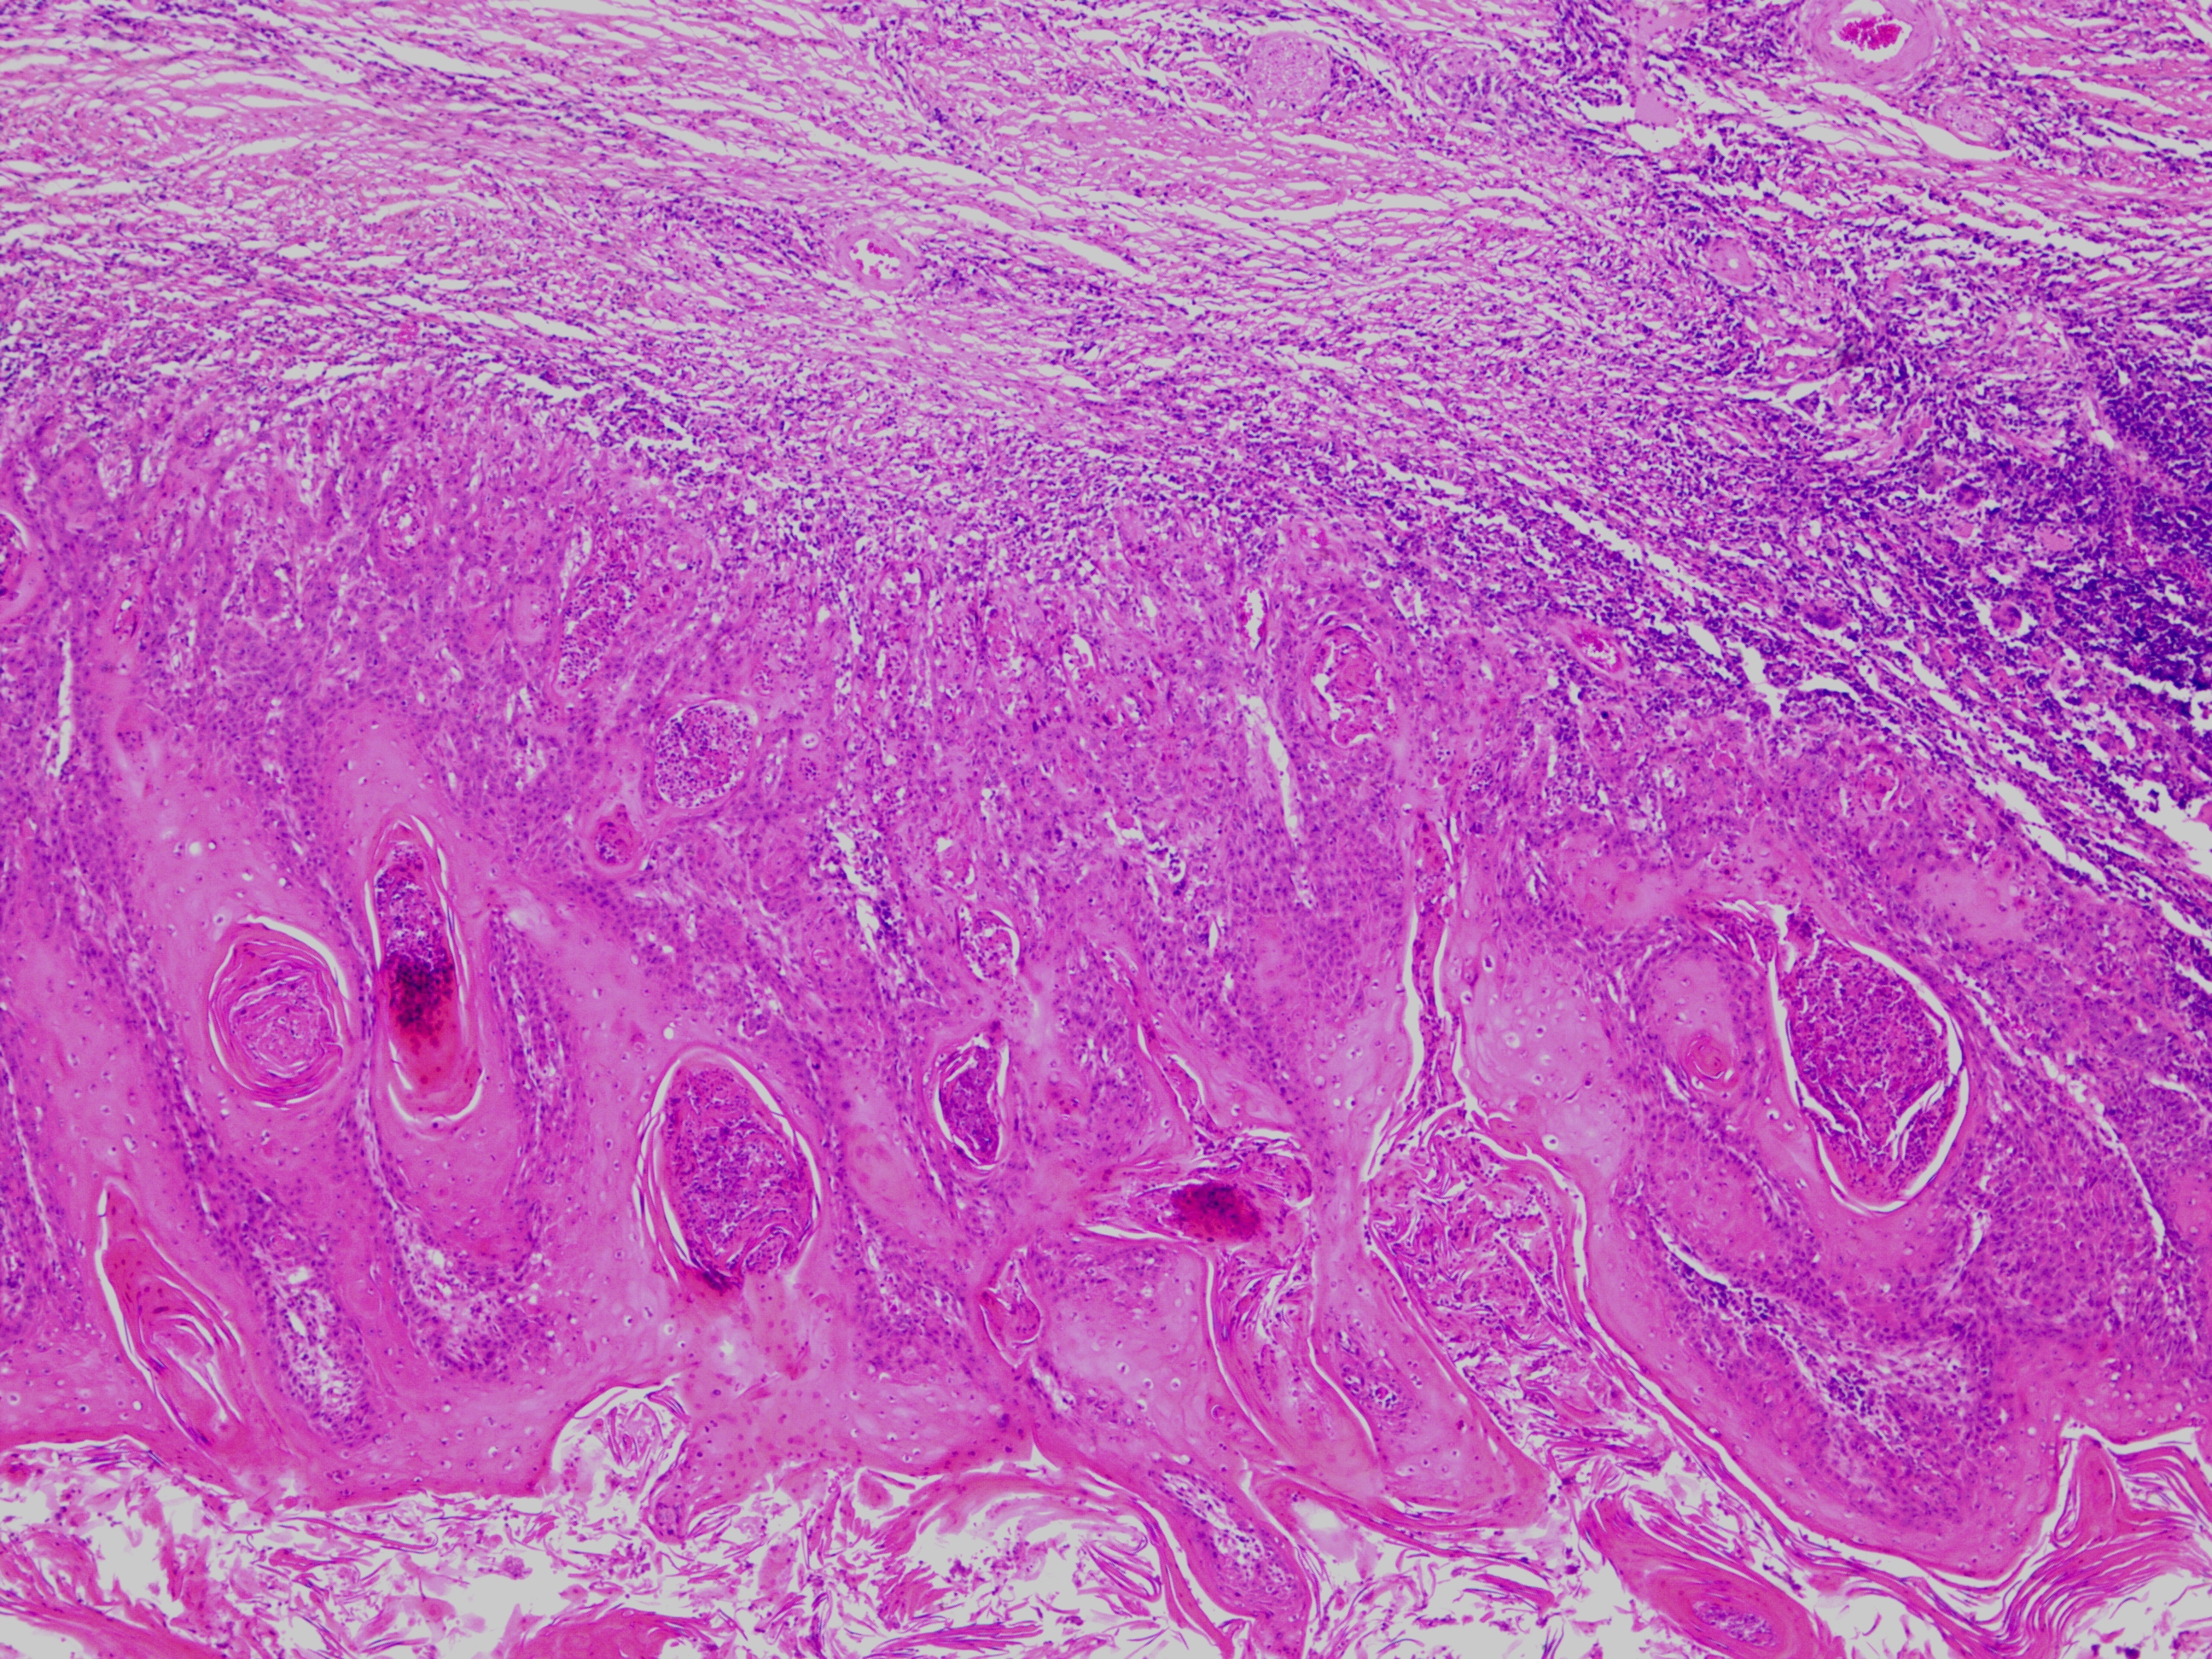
Image 1: H&E stain, ×40.
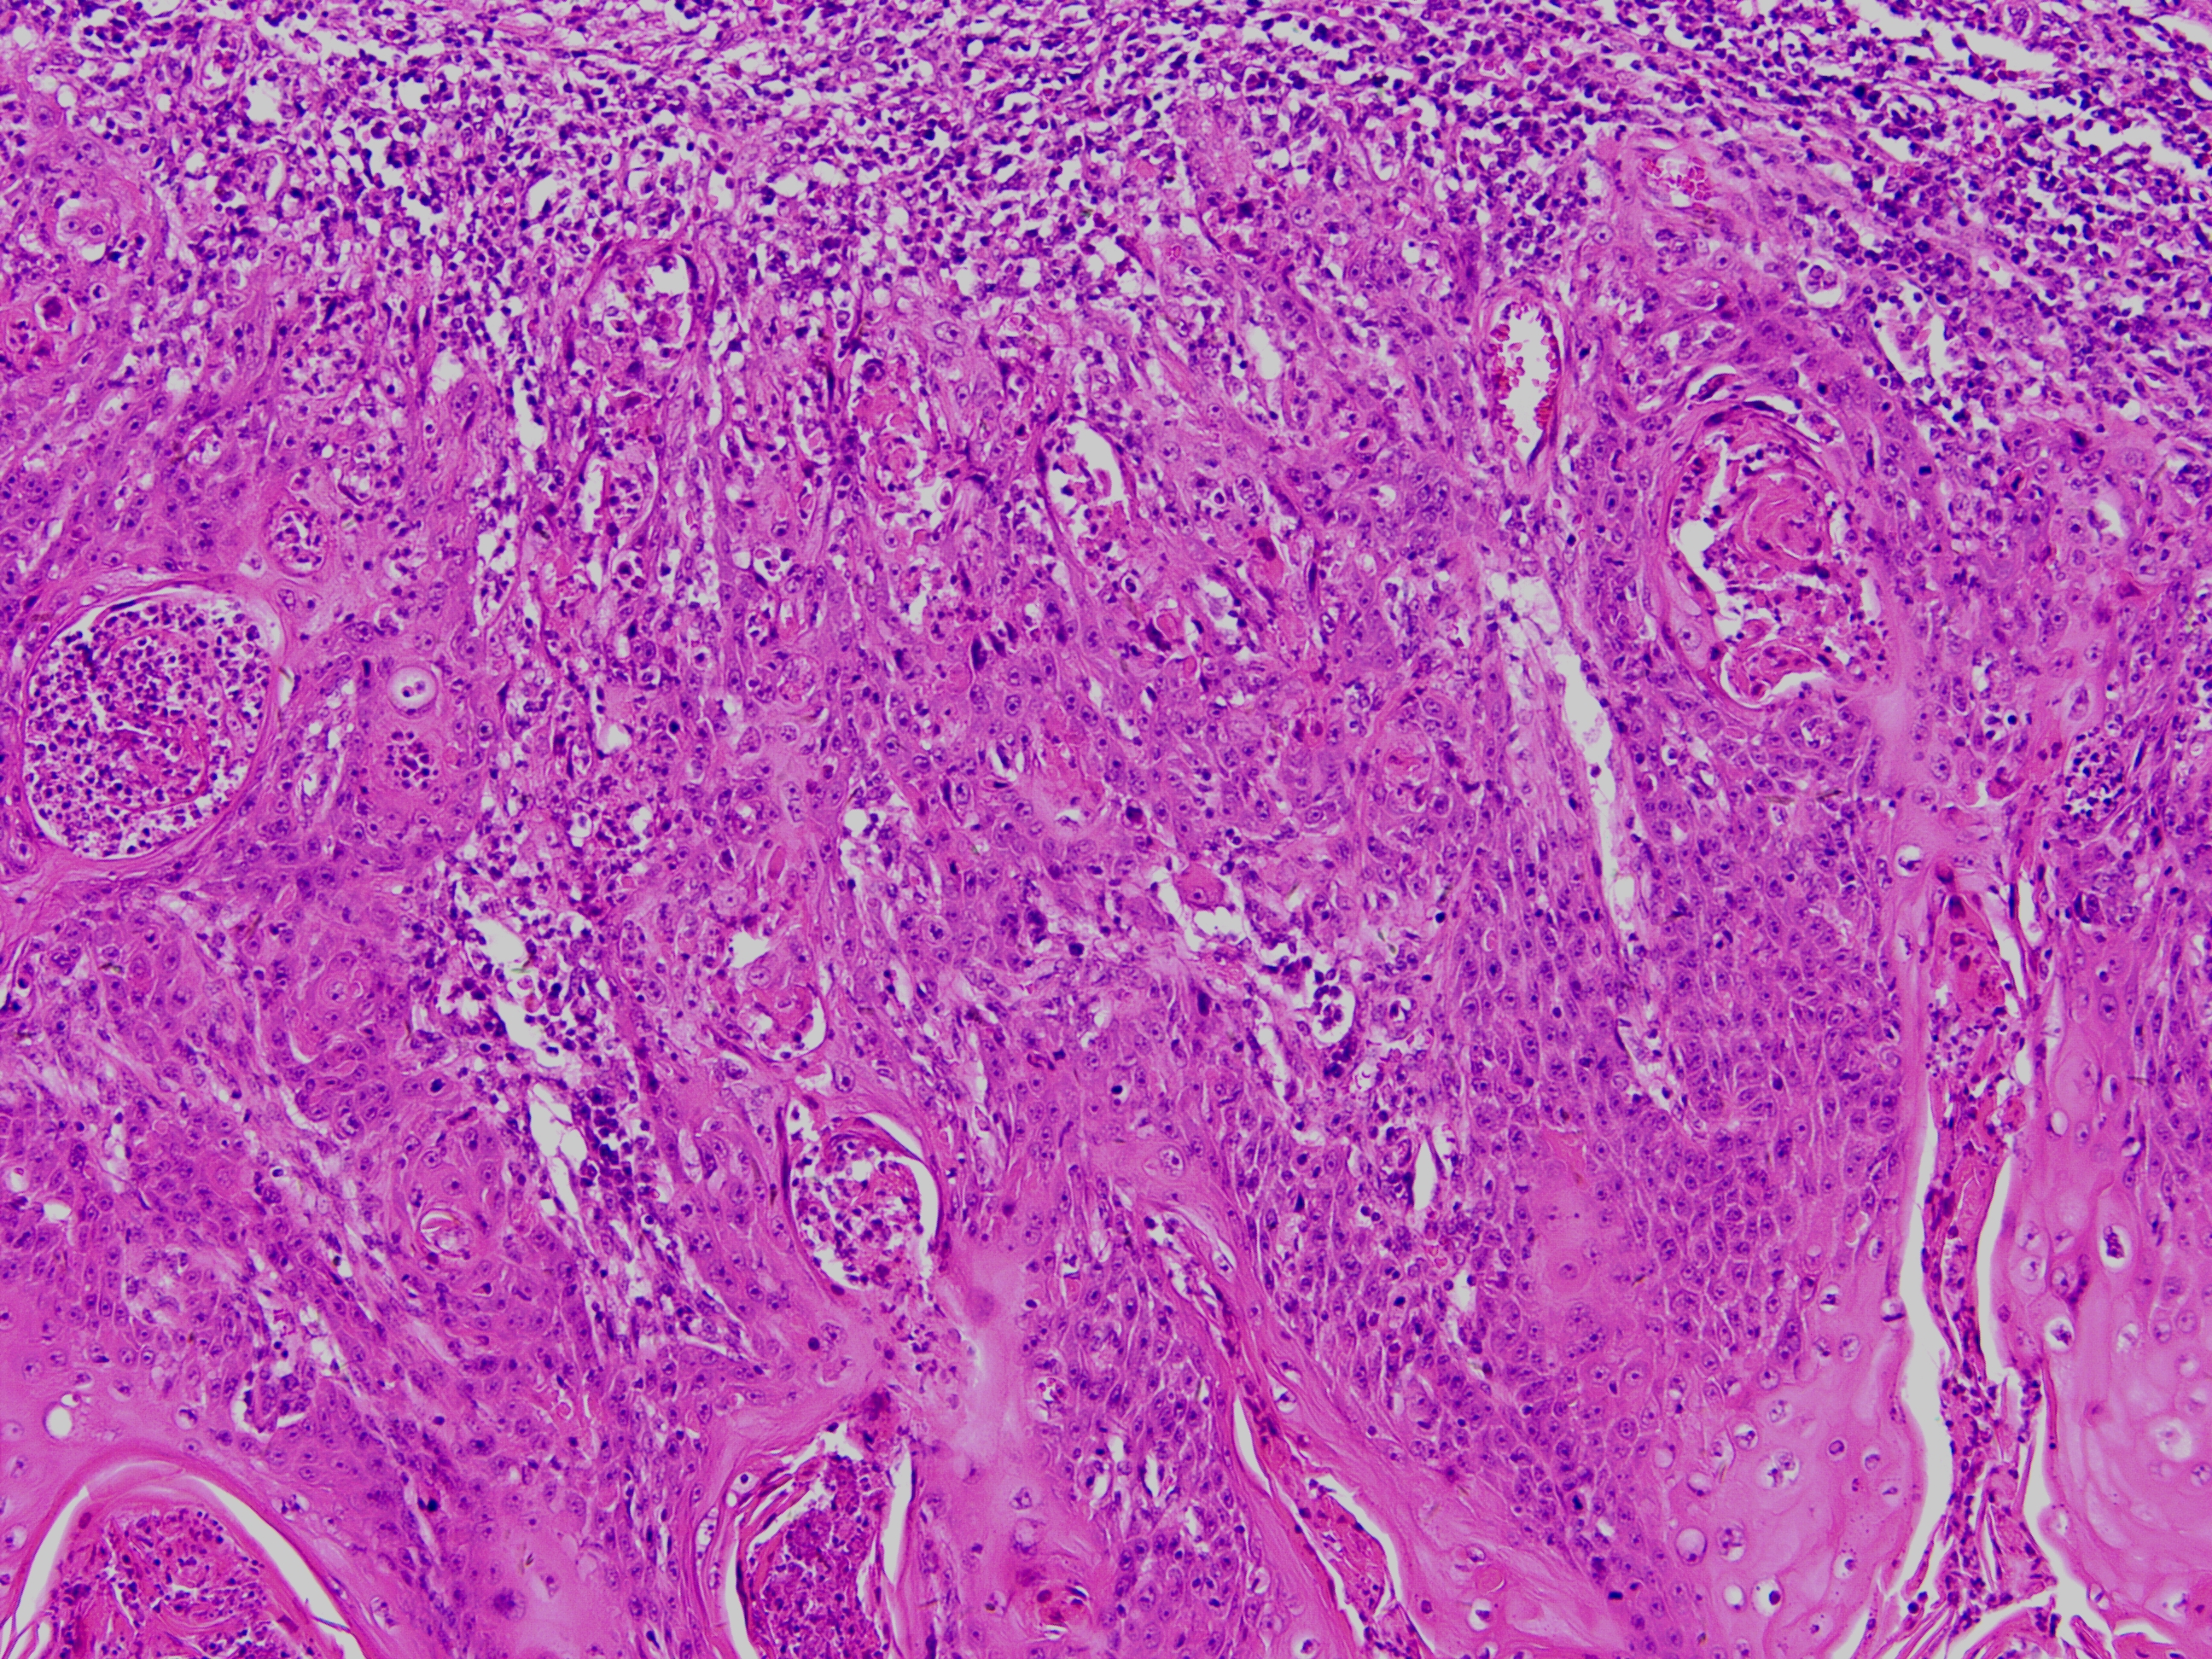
Image 2: H&E stain, ×100.
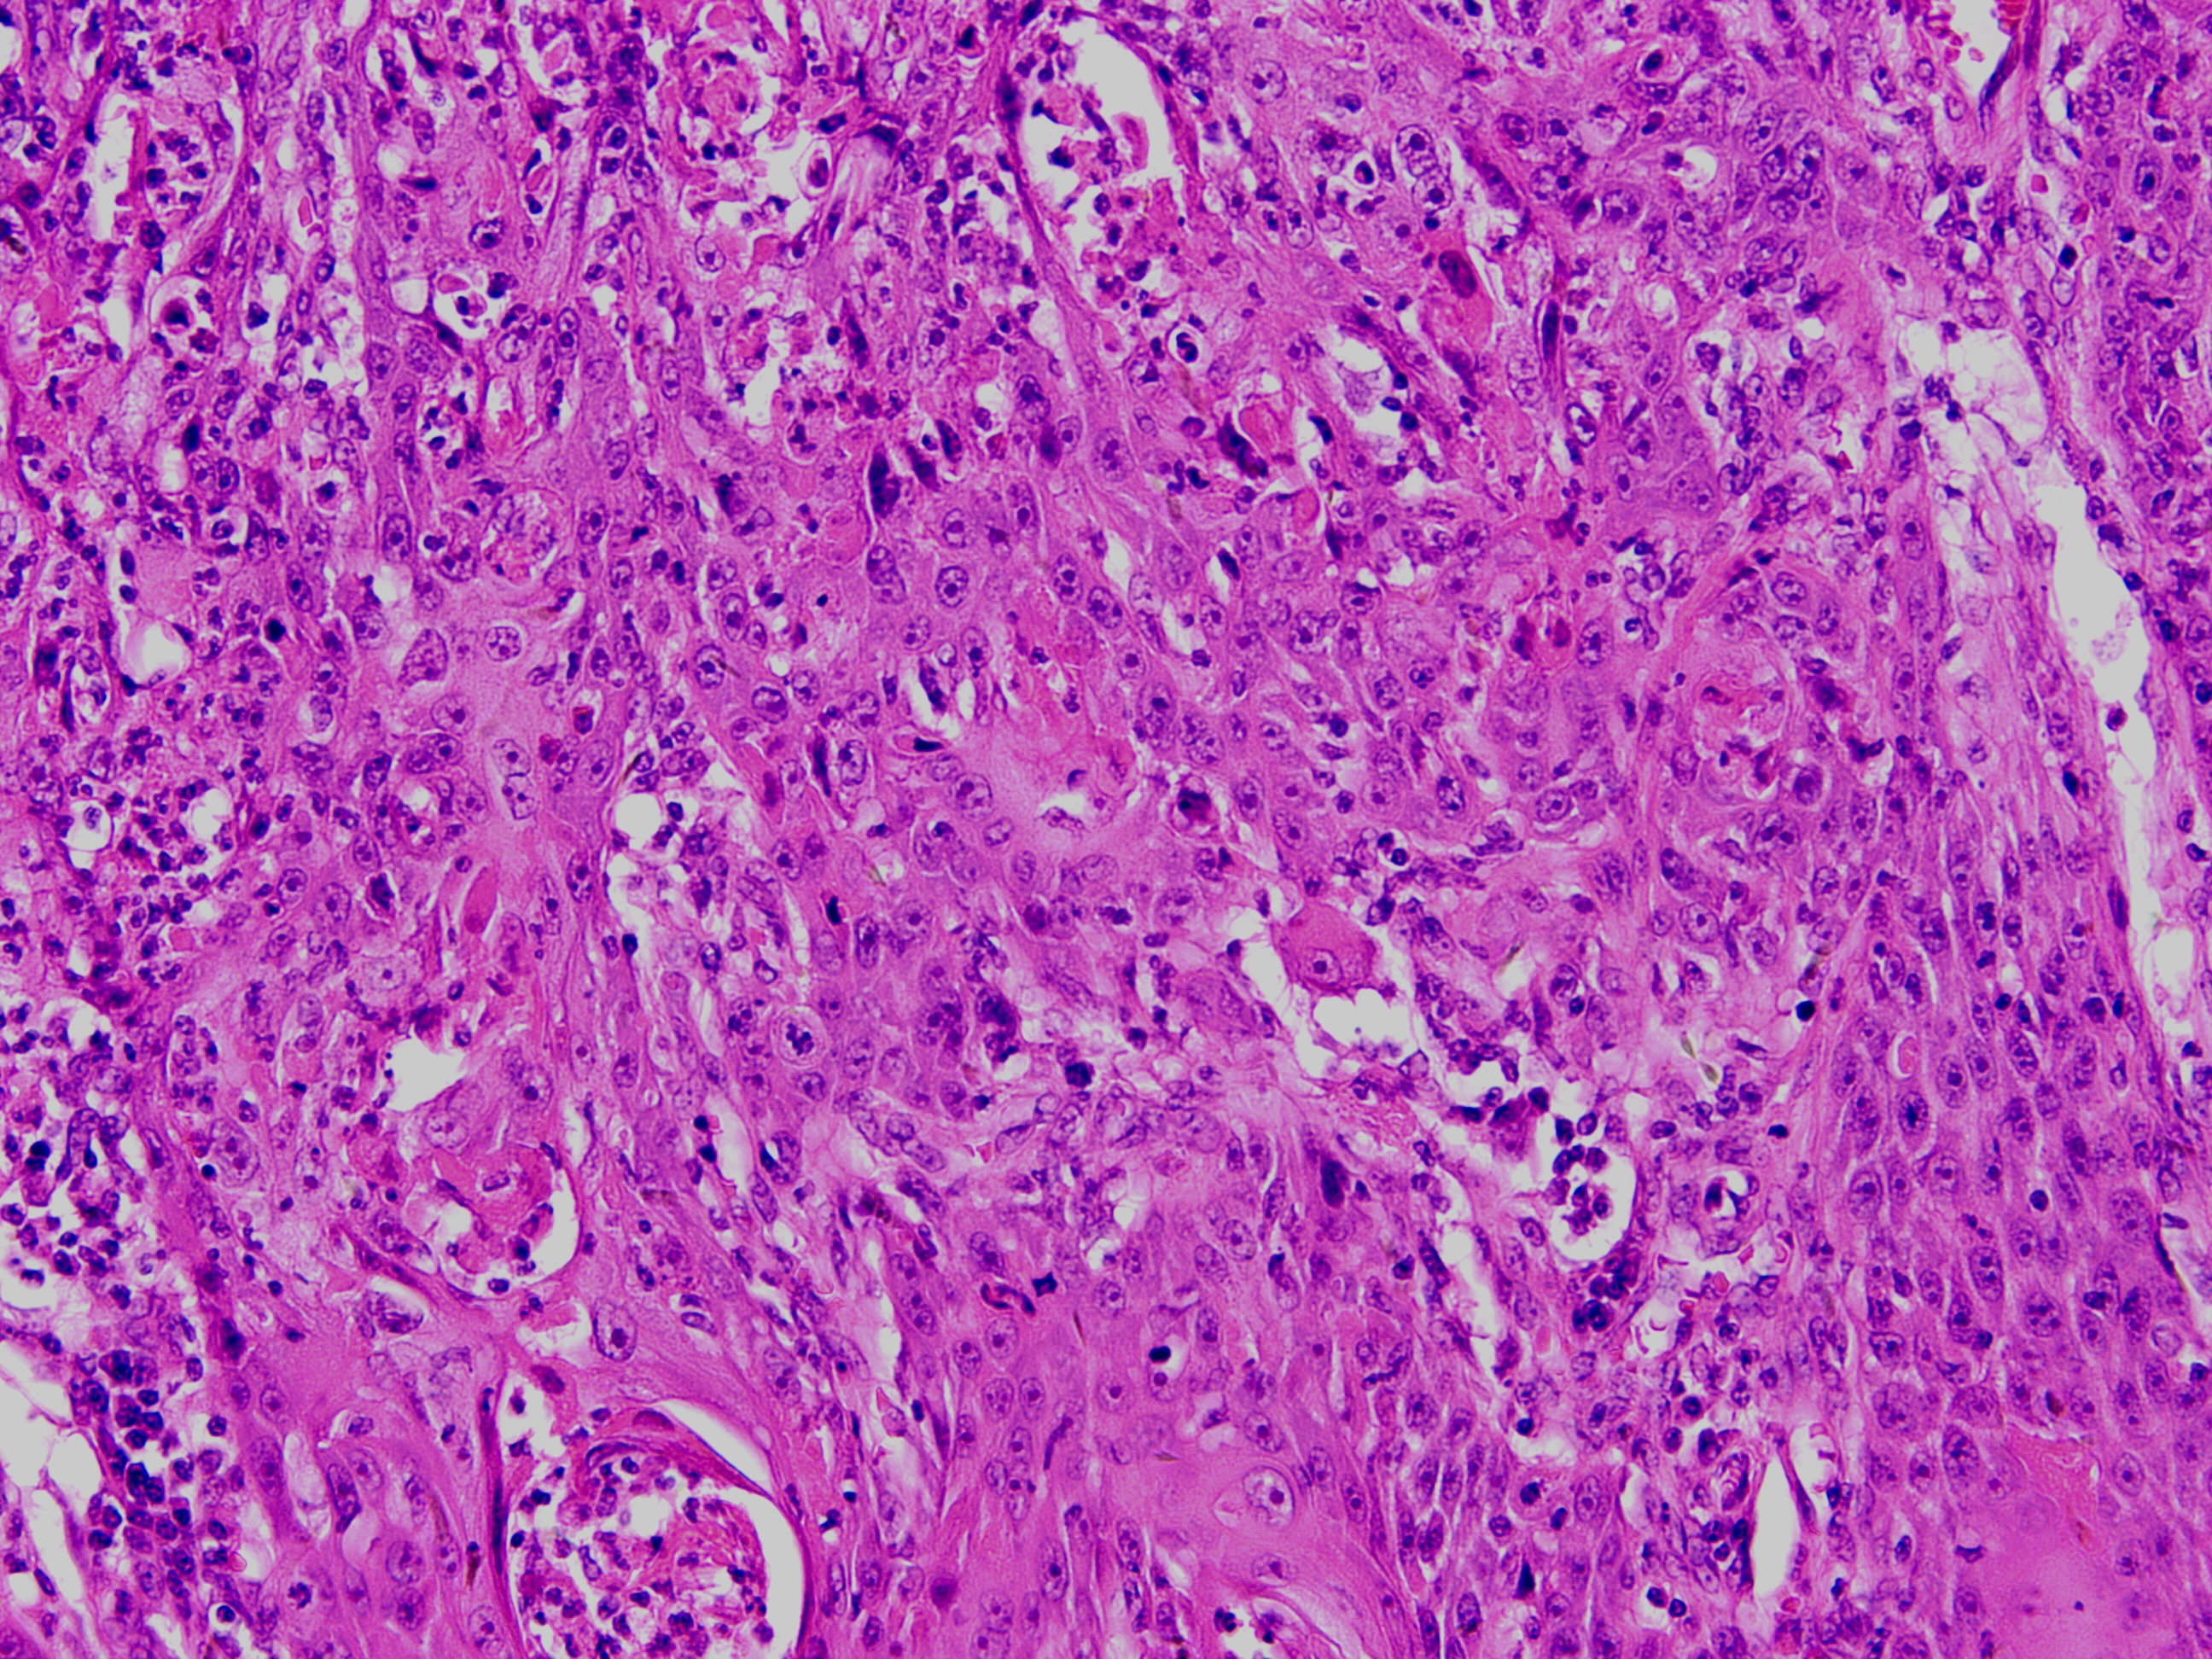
Image 3: H&E stain, ×200.
Histology of a lesion of the gingiva or jaw (H&E). The pathologist photographed the core of the tumor.
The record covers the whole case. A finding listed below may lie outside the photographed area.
Diagnosis: squamous cell carcinoma
Tumor differentiation: well differentiated
Perineural invasion: none recorded
Vascular invasion: none recorded
Regional lymph node metastasis: none recorded
Resection margin: clear of tumor